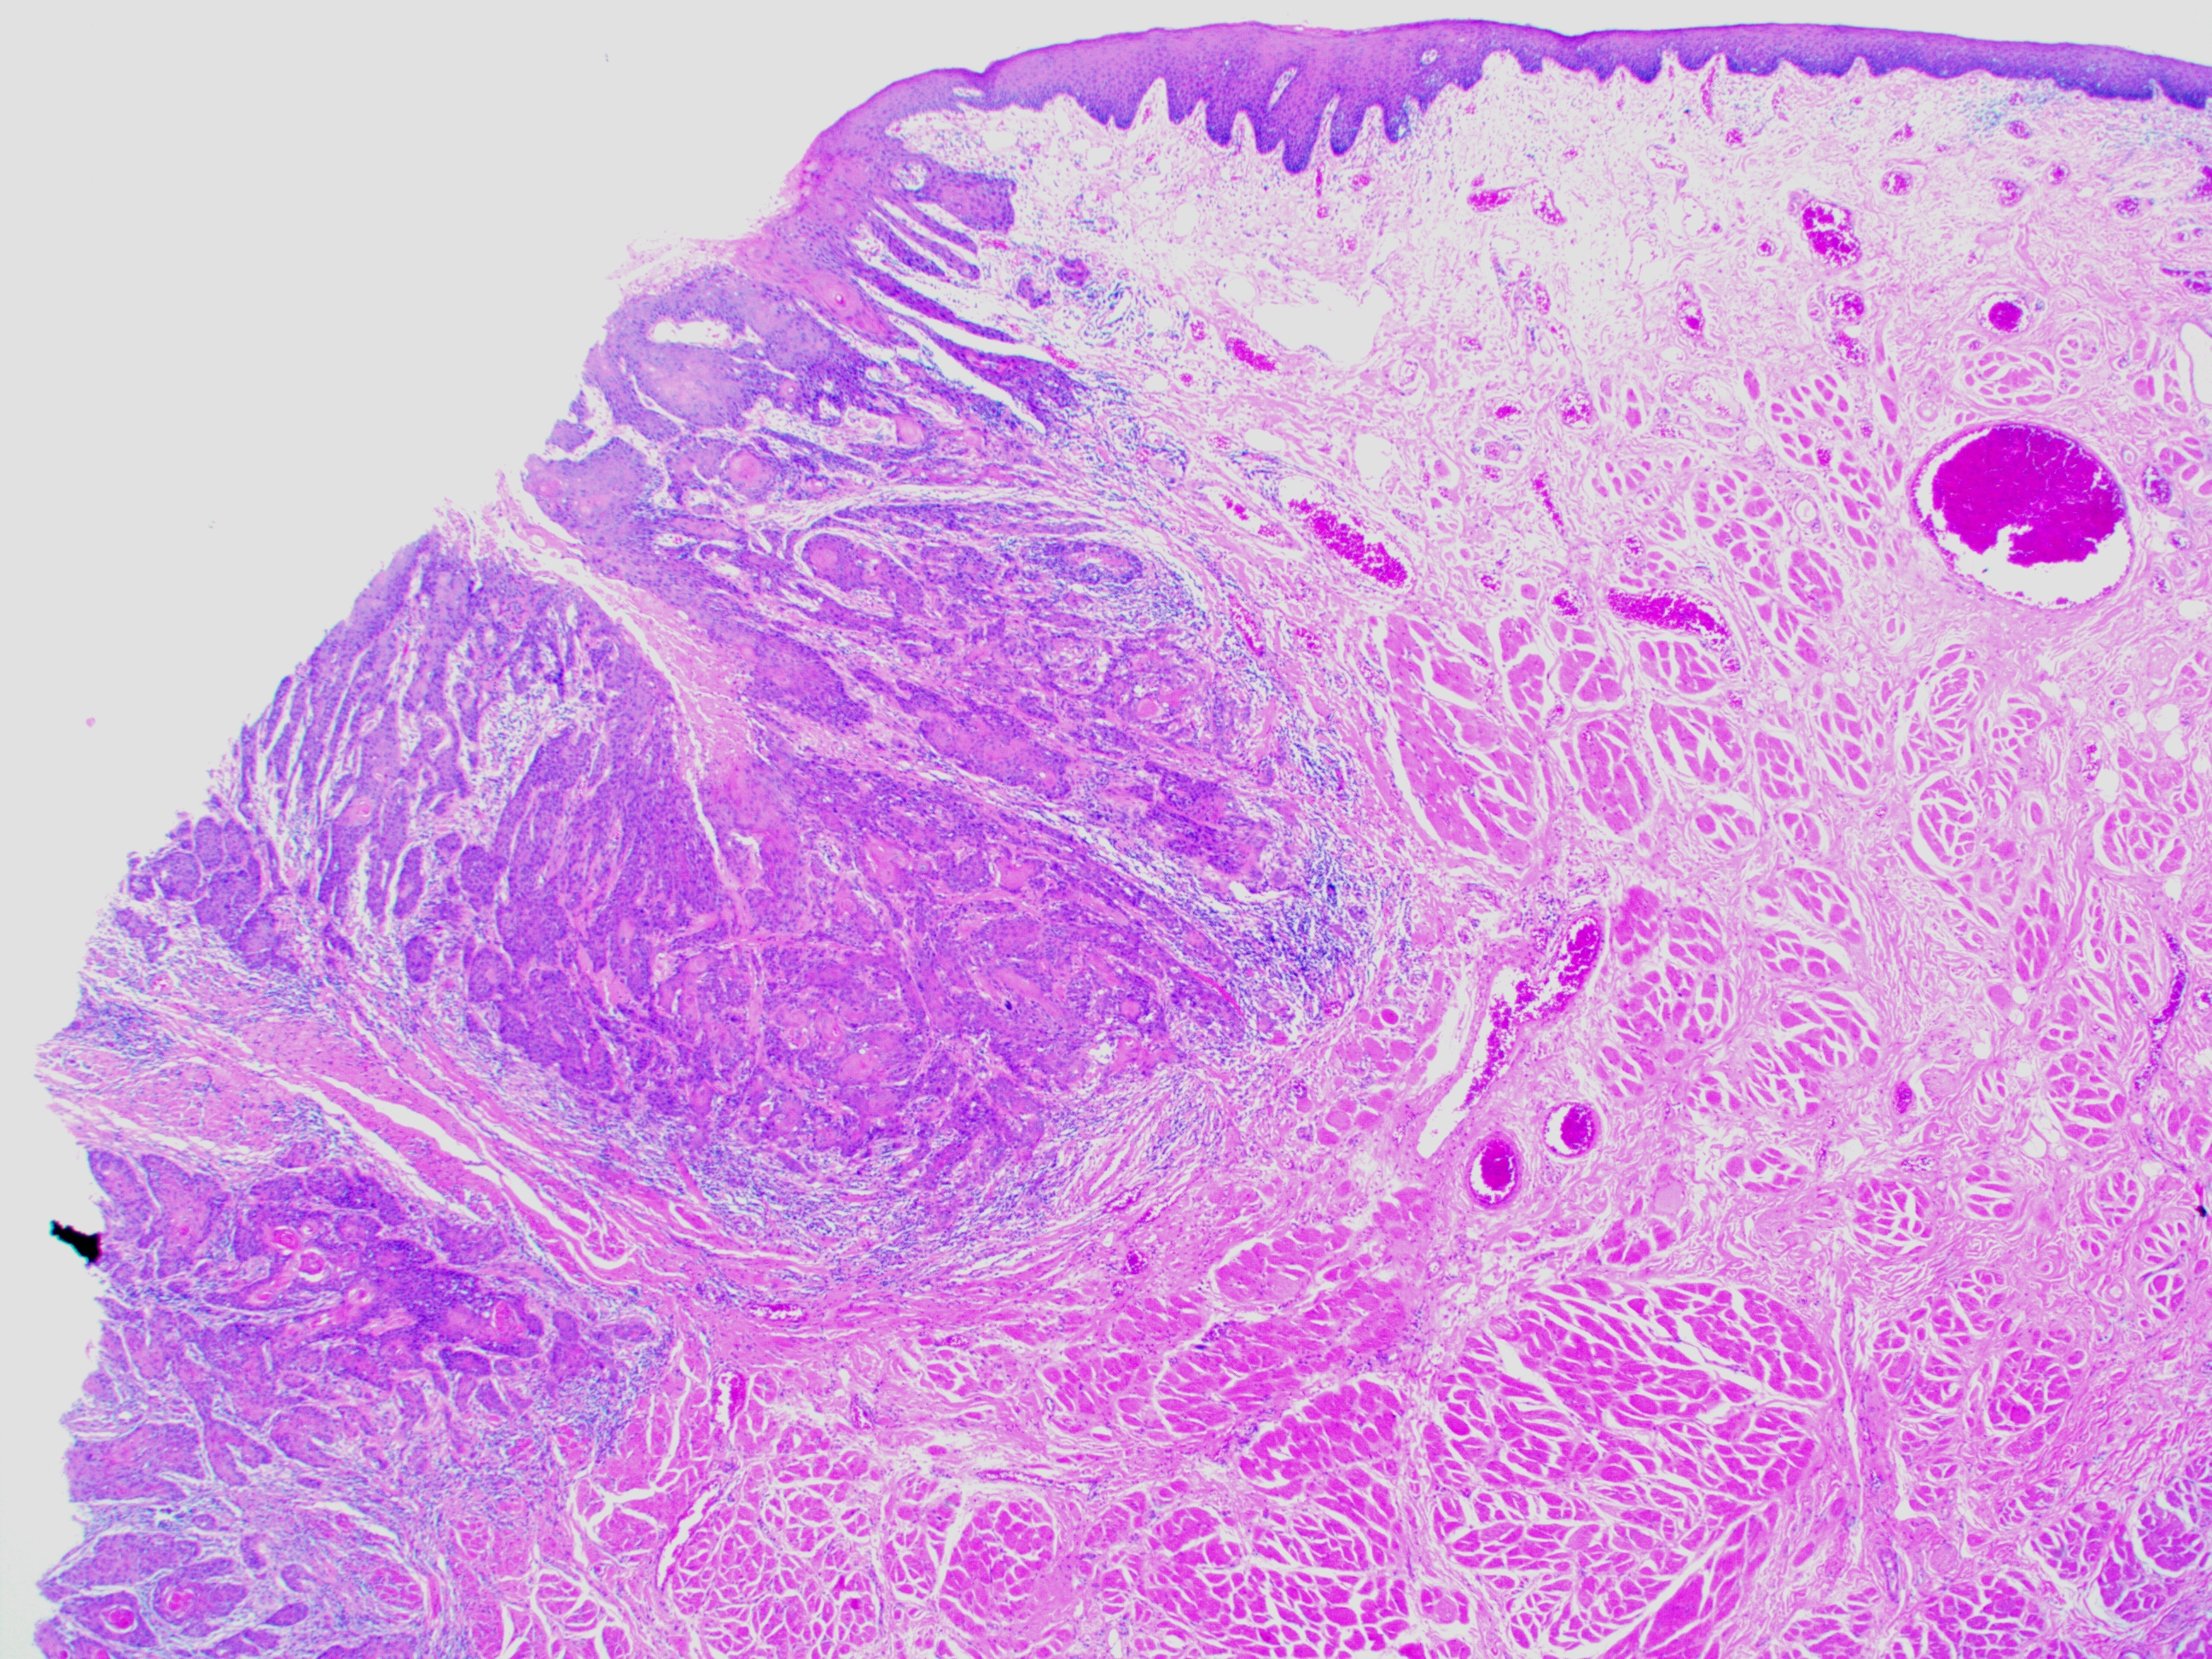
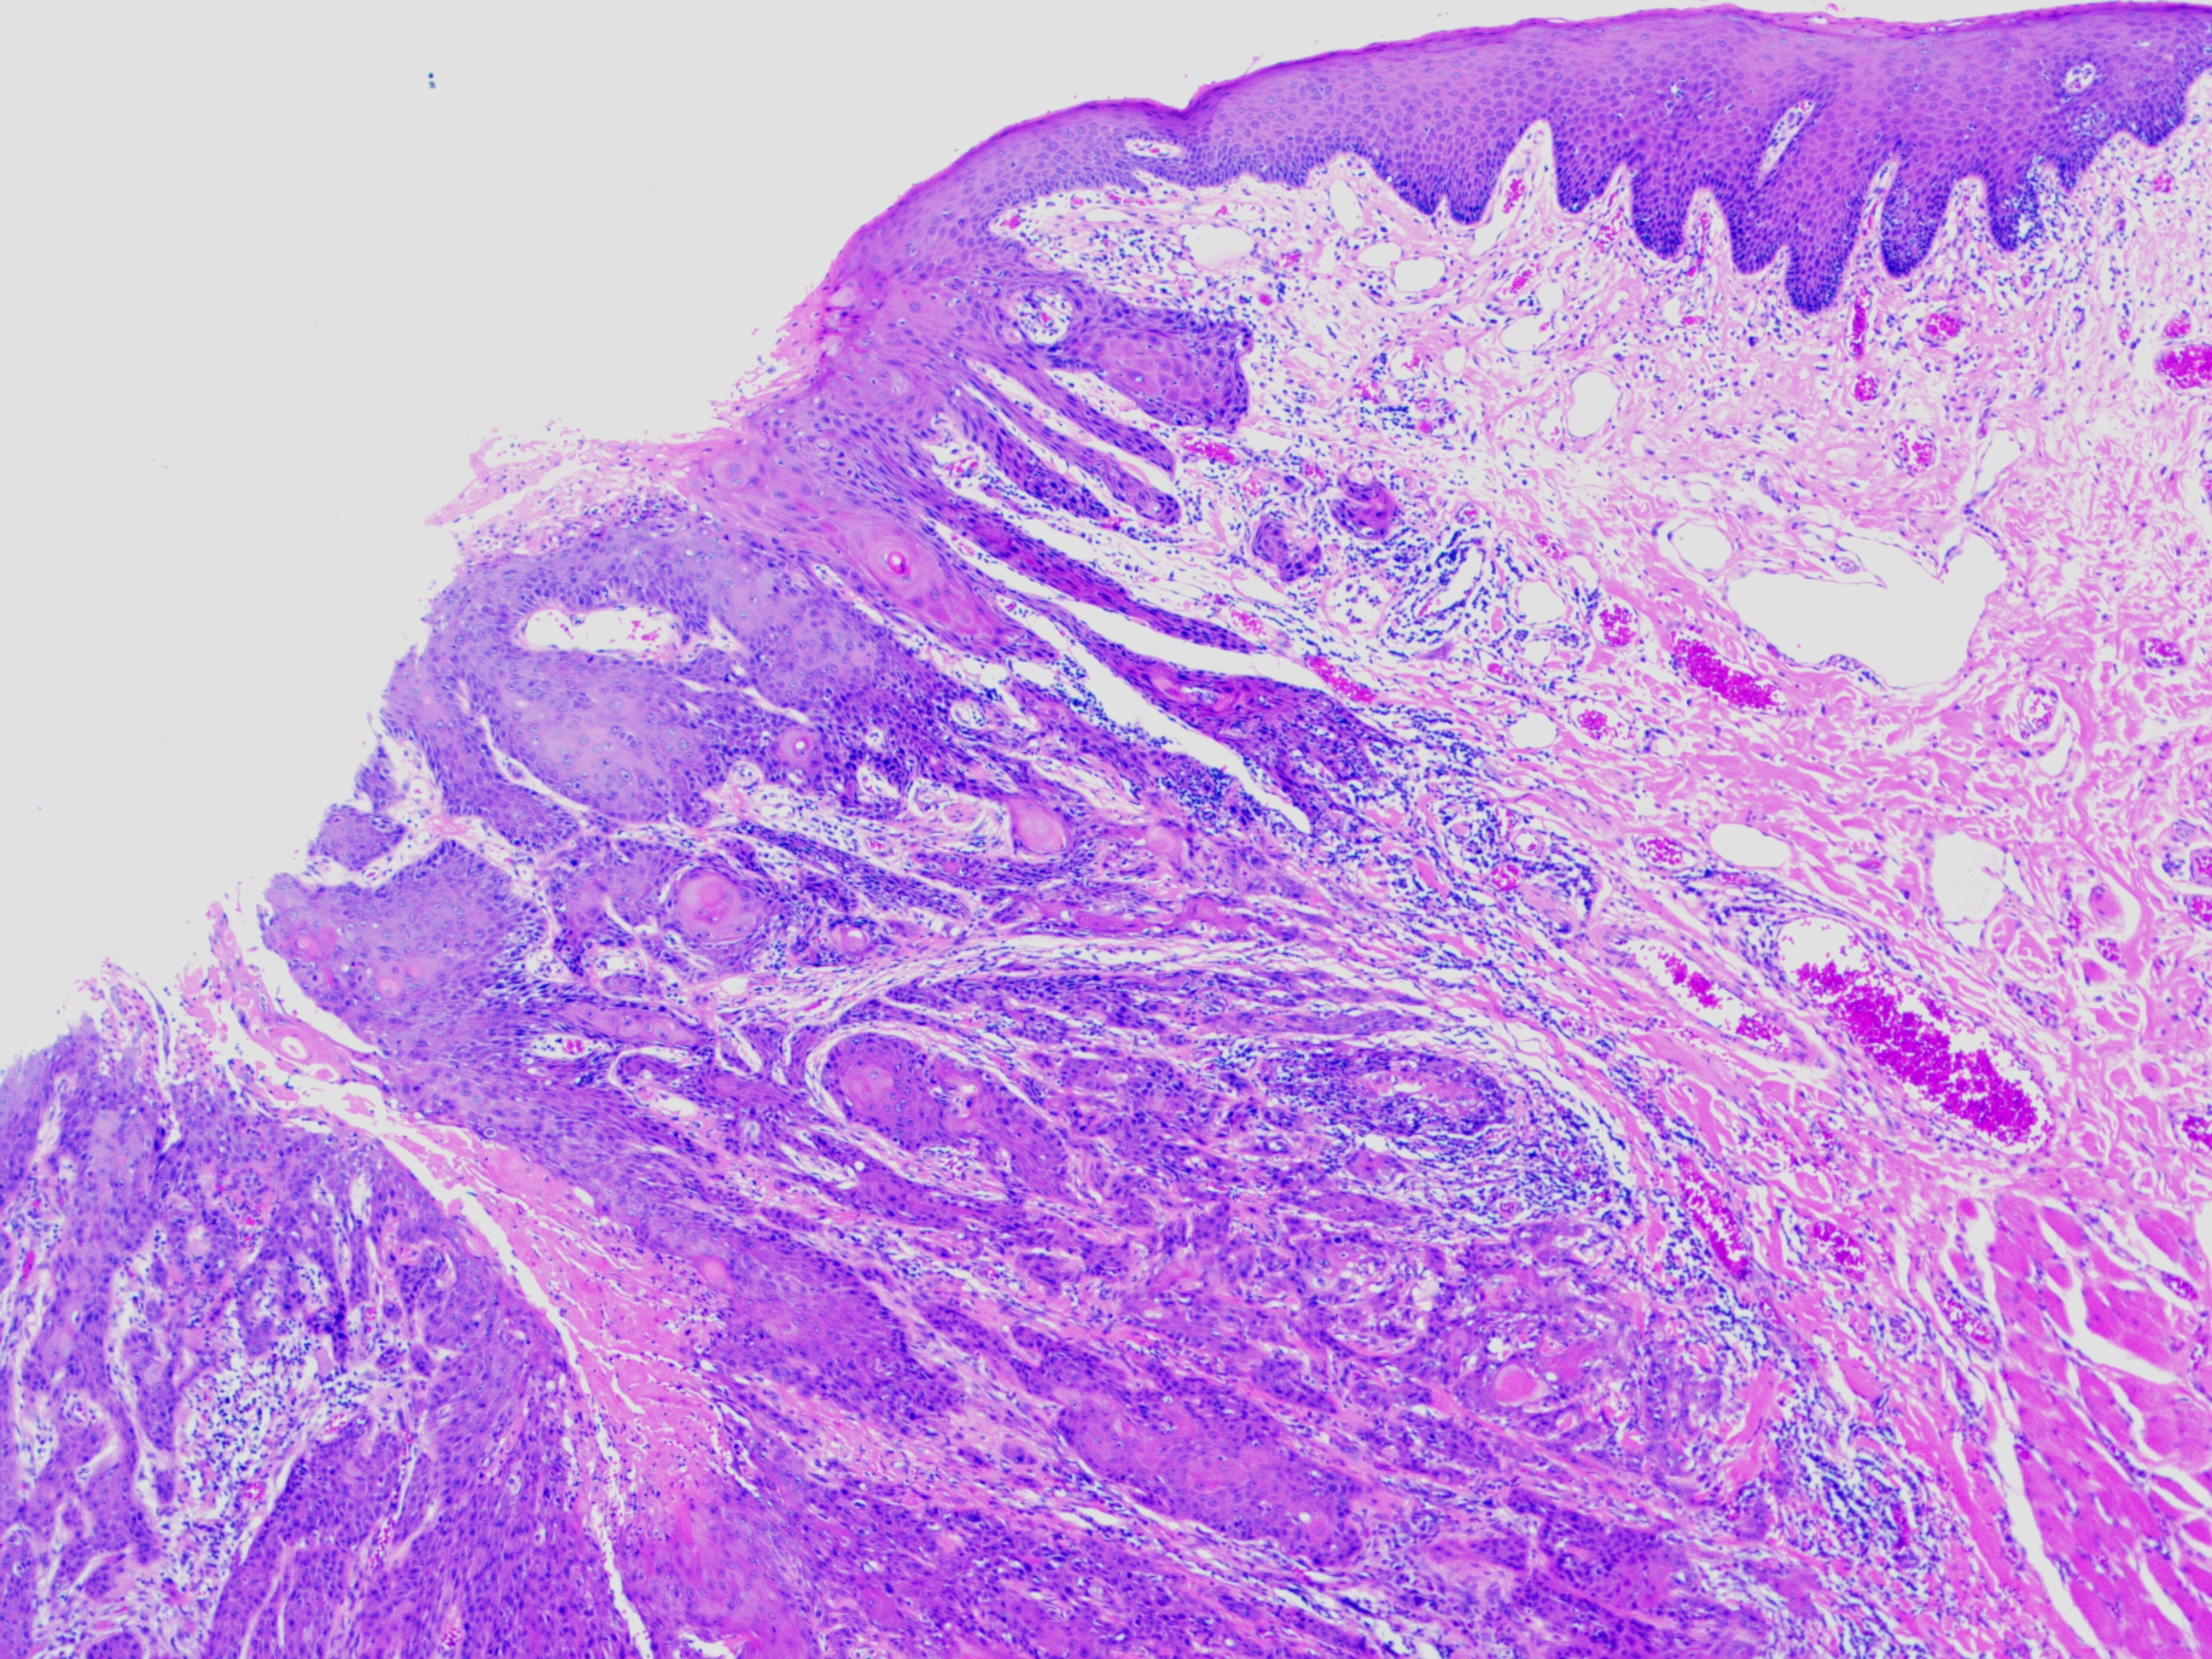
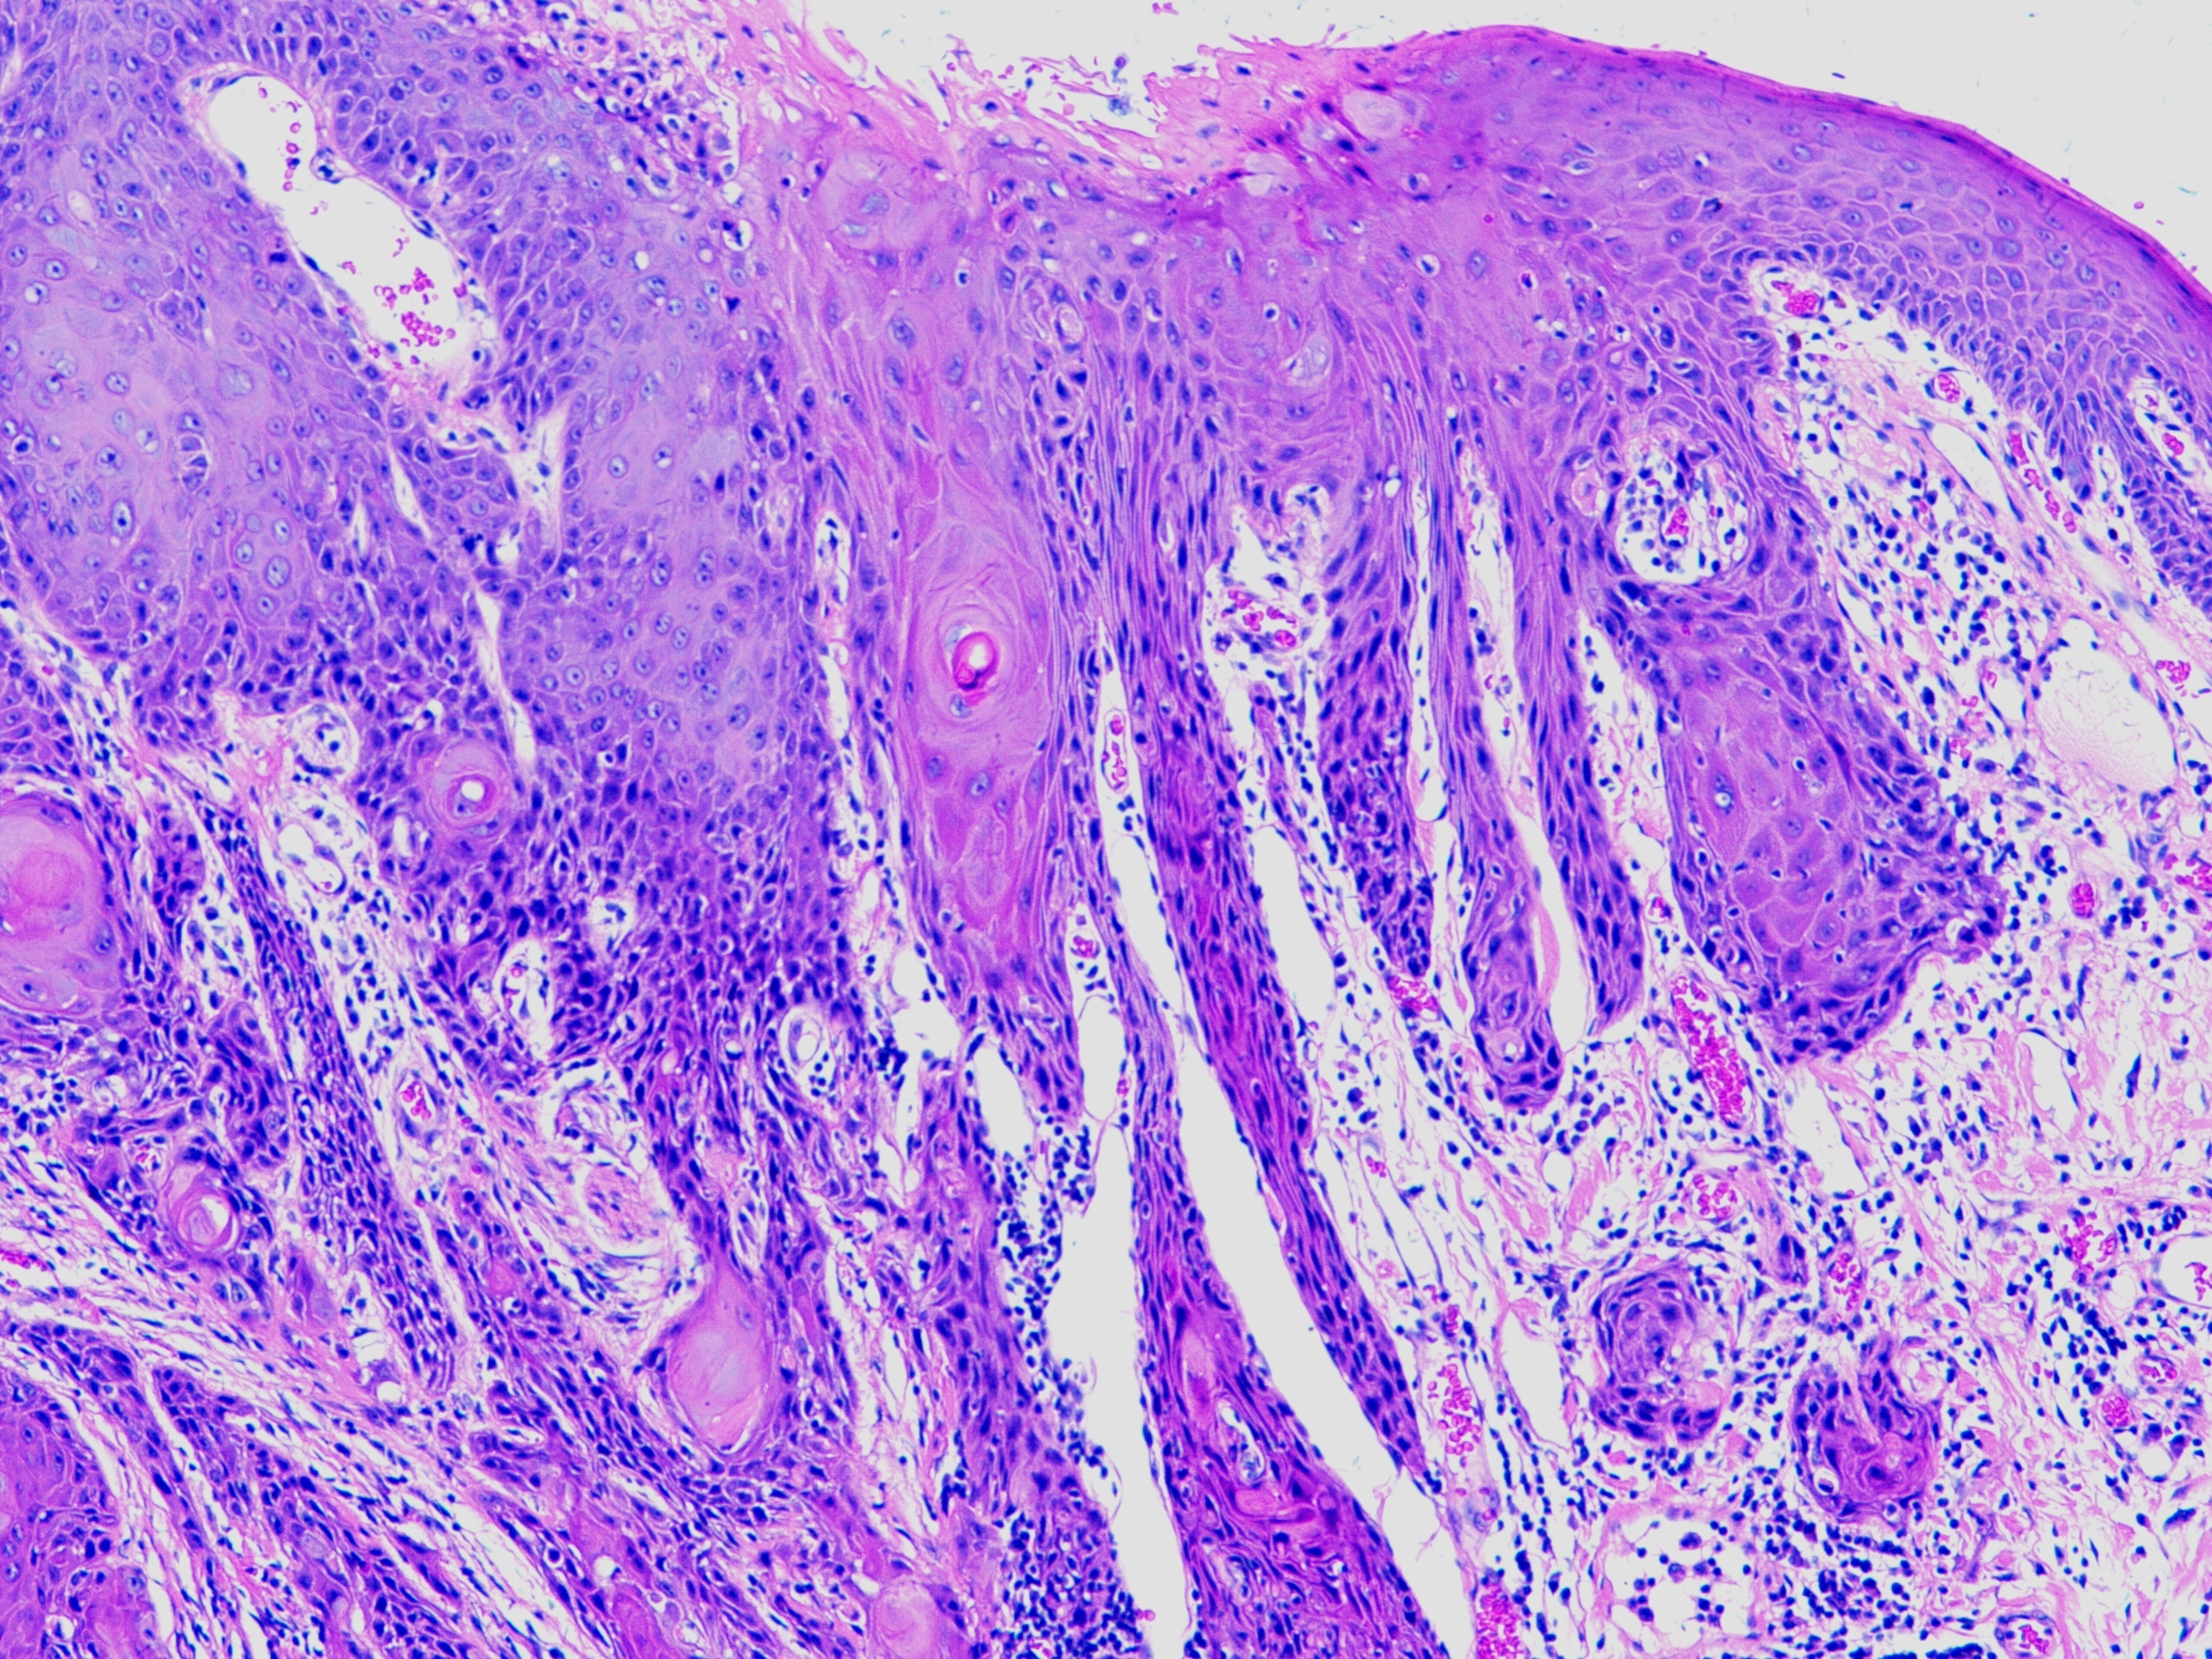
Light microscopy, hematoxylin and eosin stain, tissue from the gingiva or jaw. In view is the lesion using 2x, 4x and 10x objectives, in that order.
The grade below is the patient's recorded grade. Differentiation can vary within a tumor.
The recorded diagnosis is squamous cell carcinoma, well differentiated.